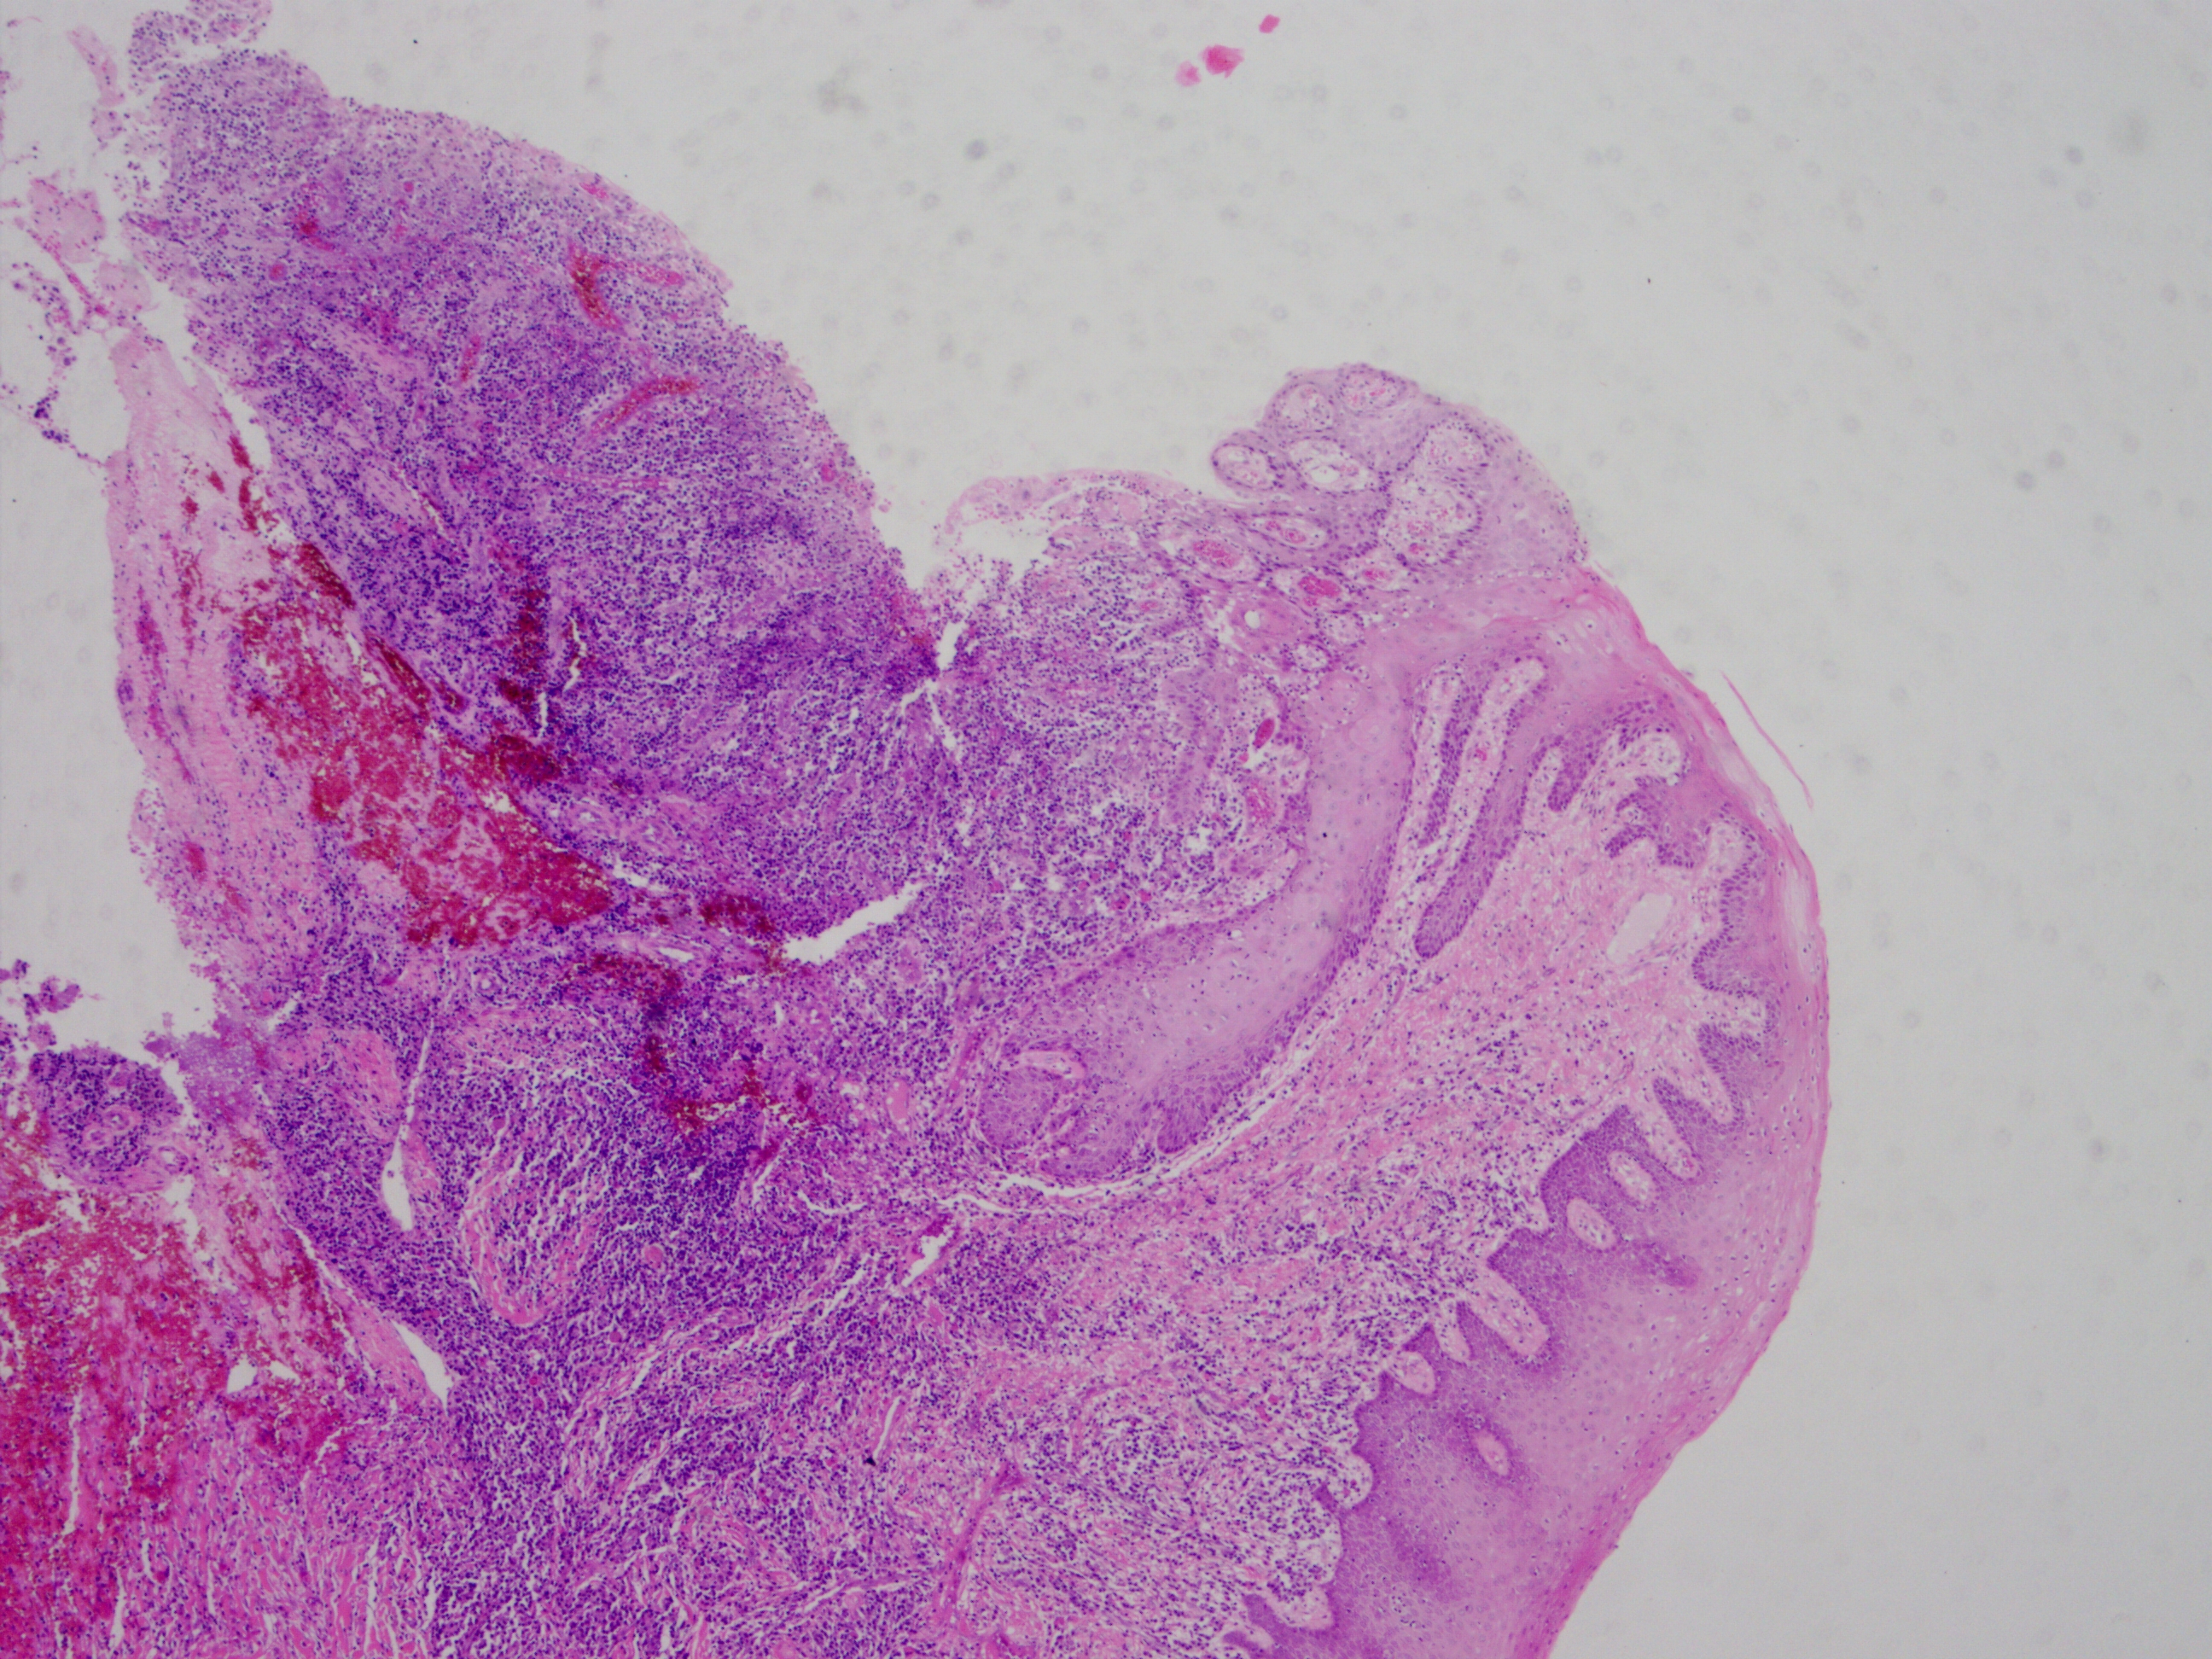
Figure 1. H&E, 4x objective.
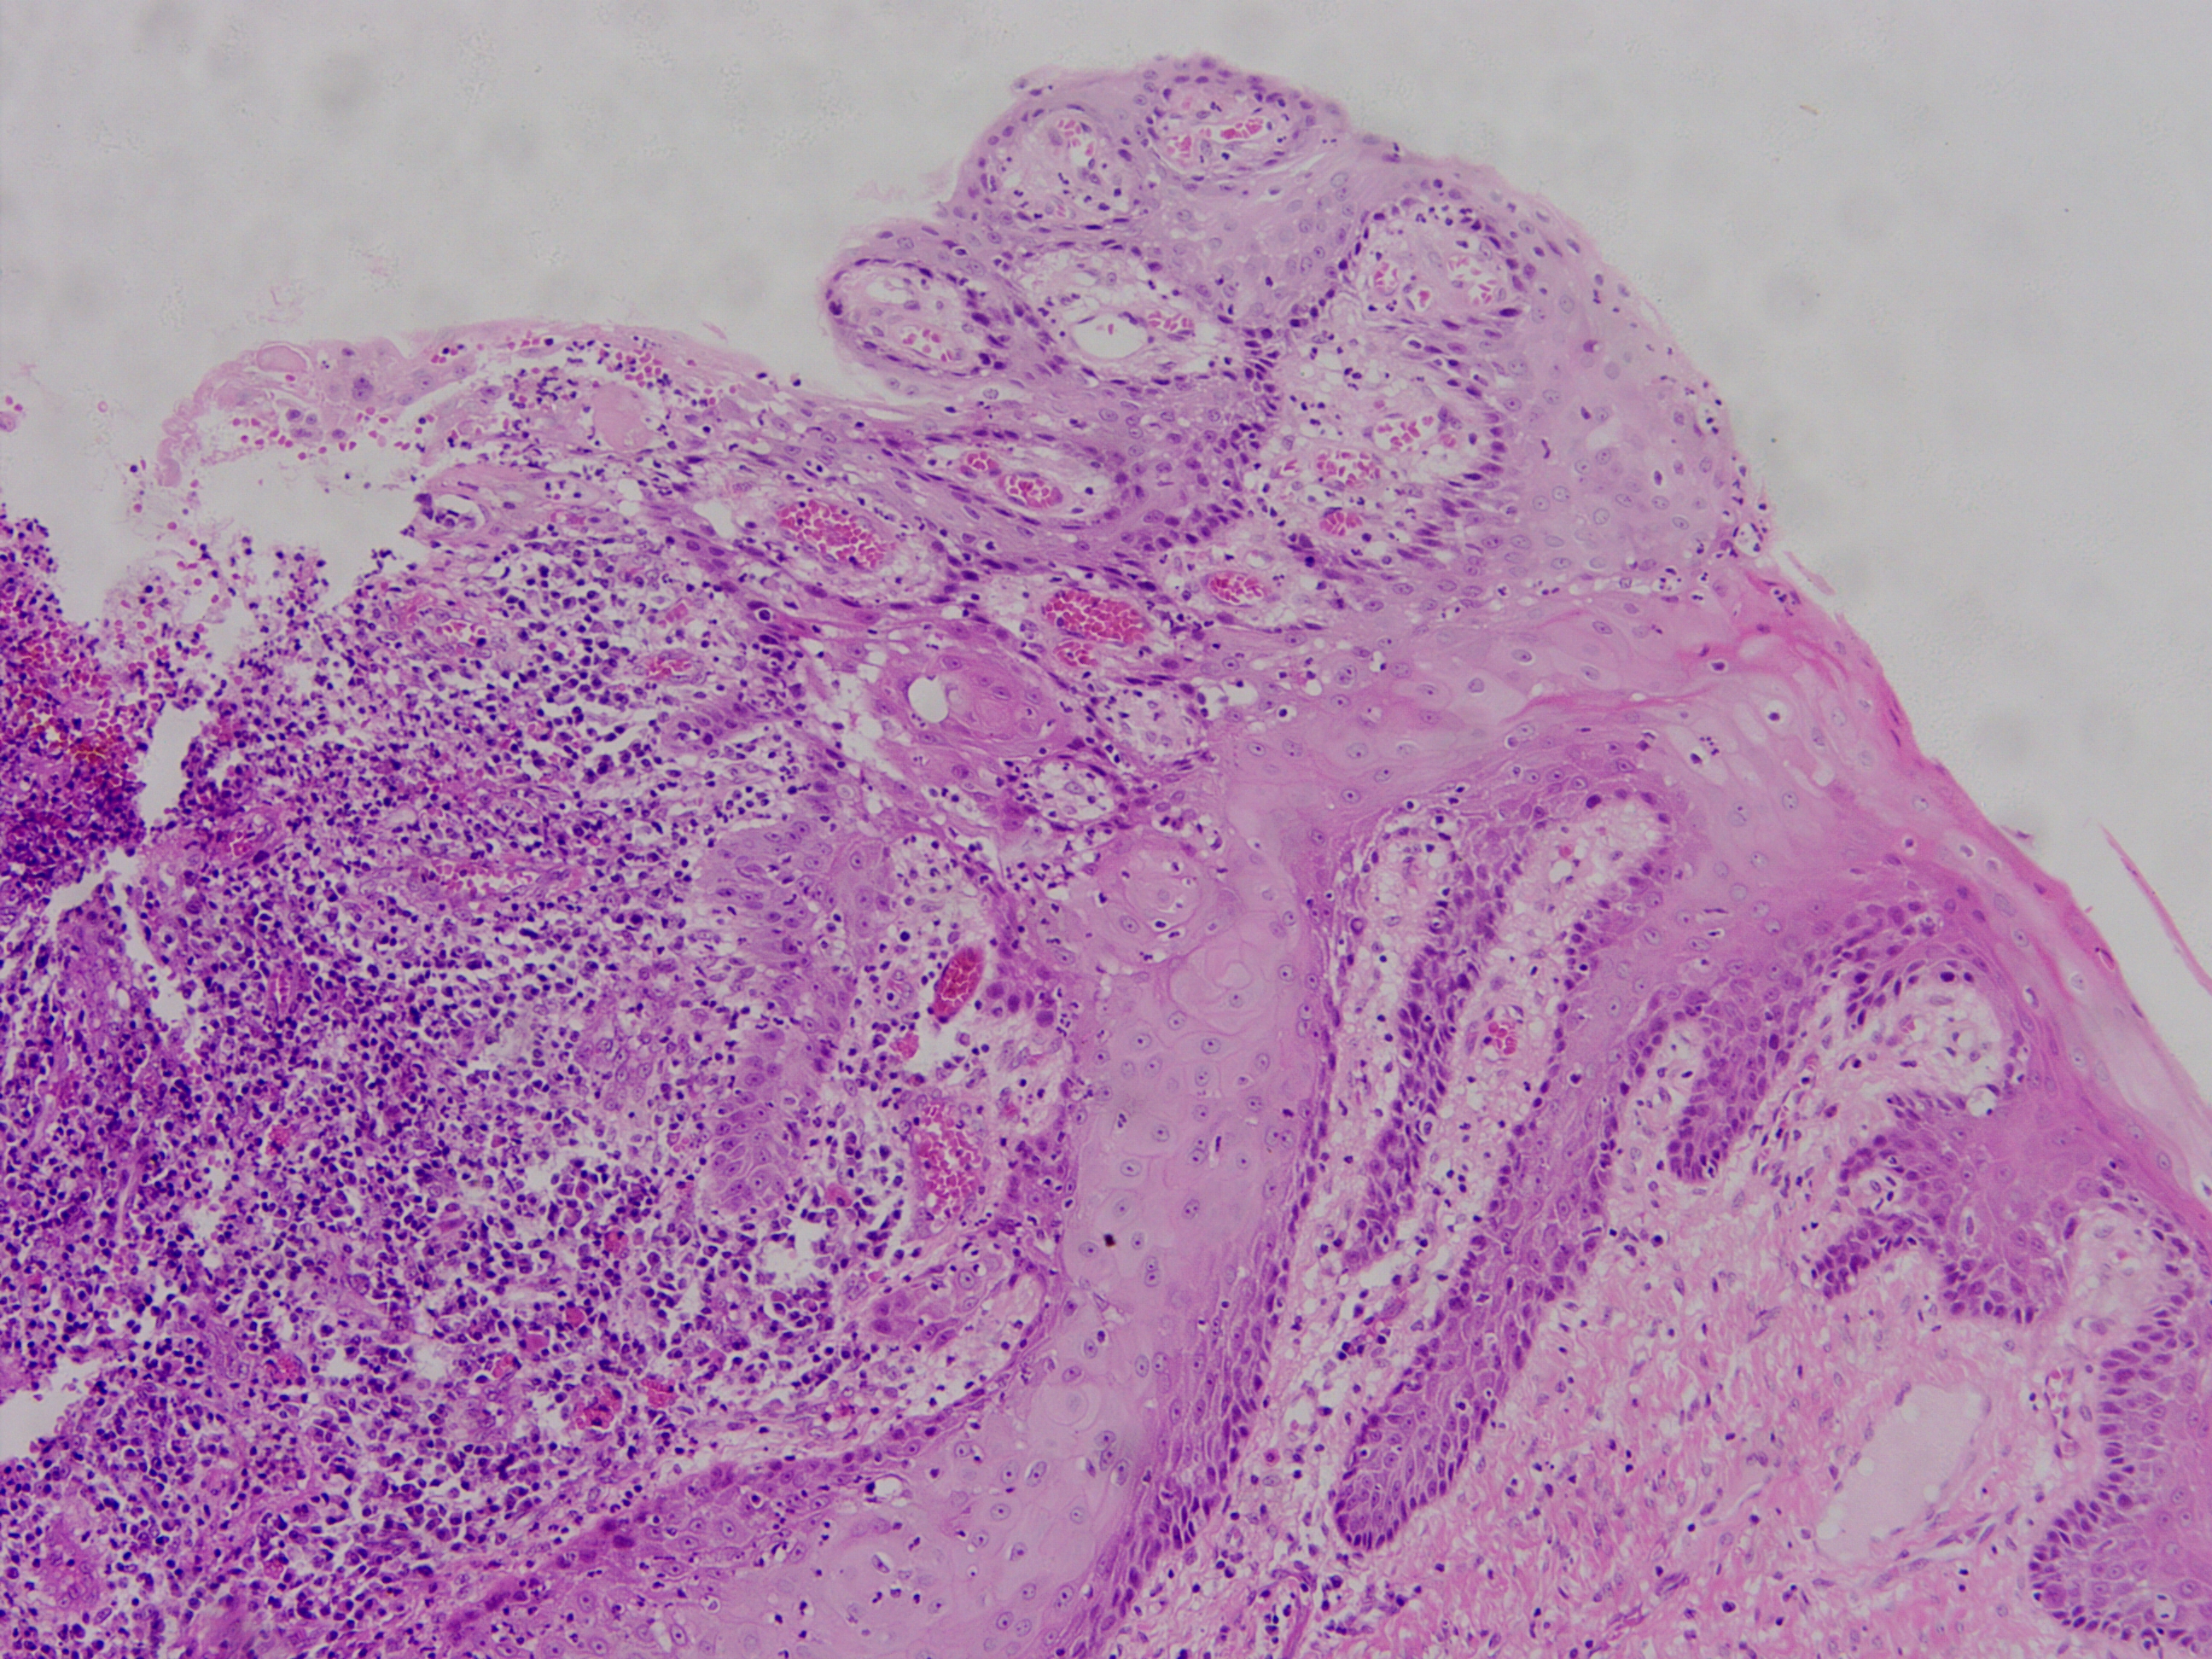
Figure 2. H&E, 10x objective.
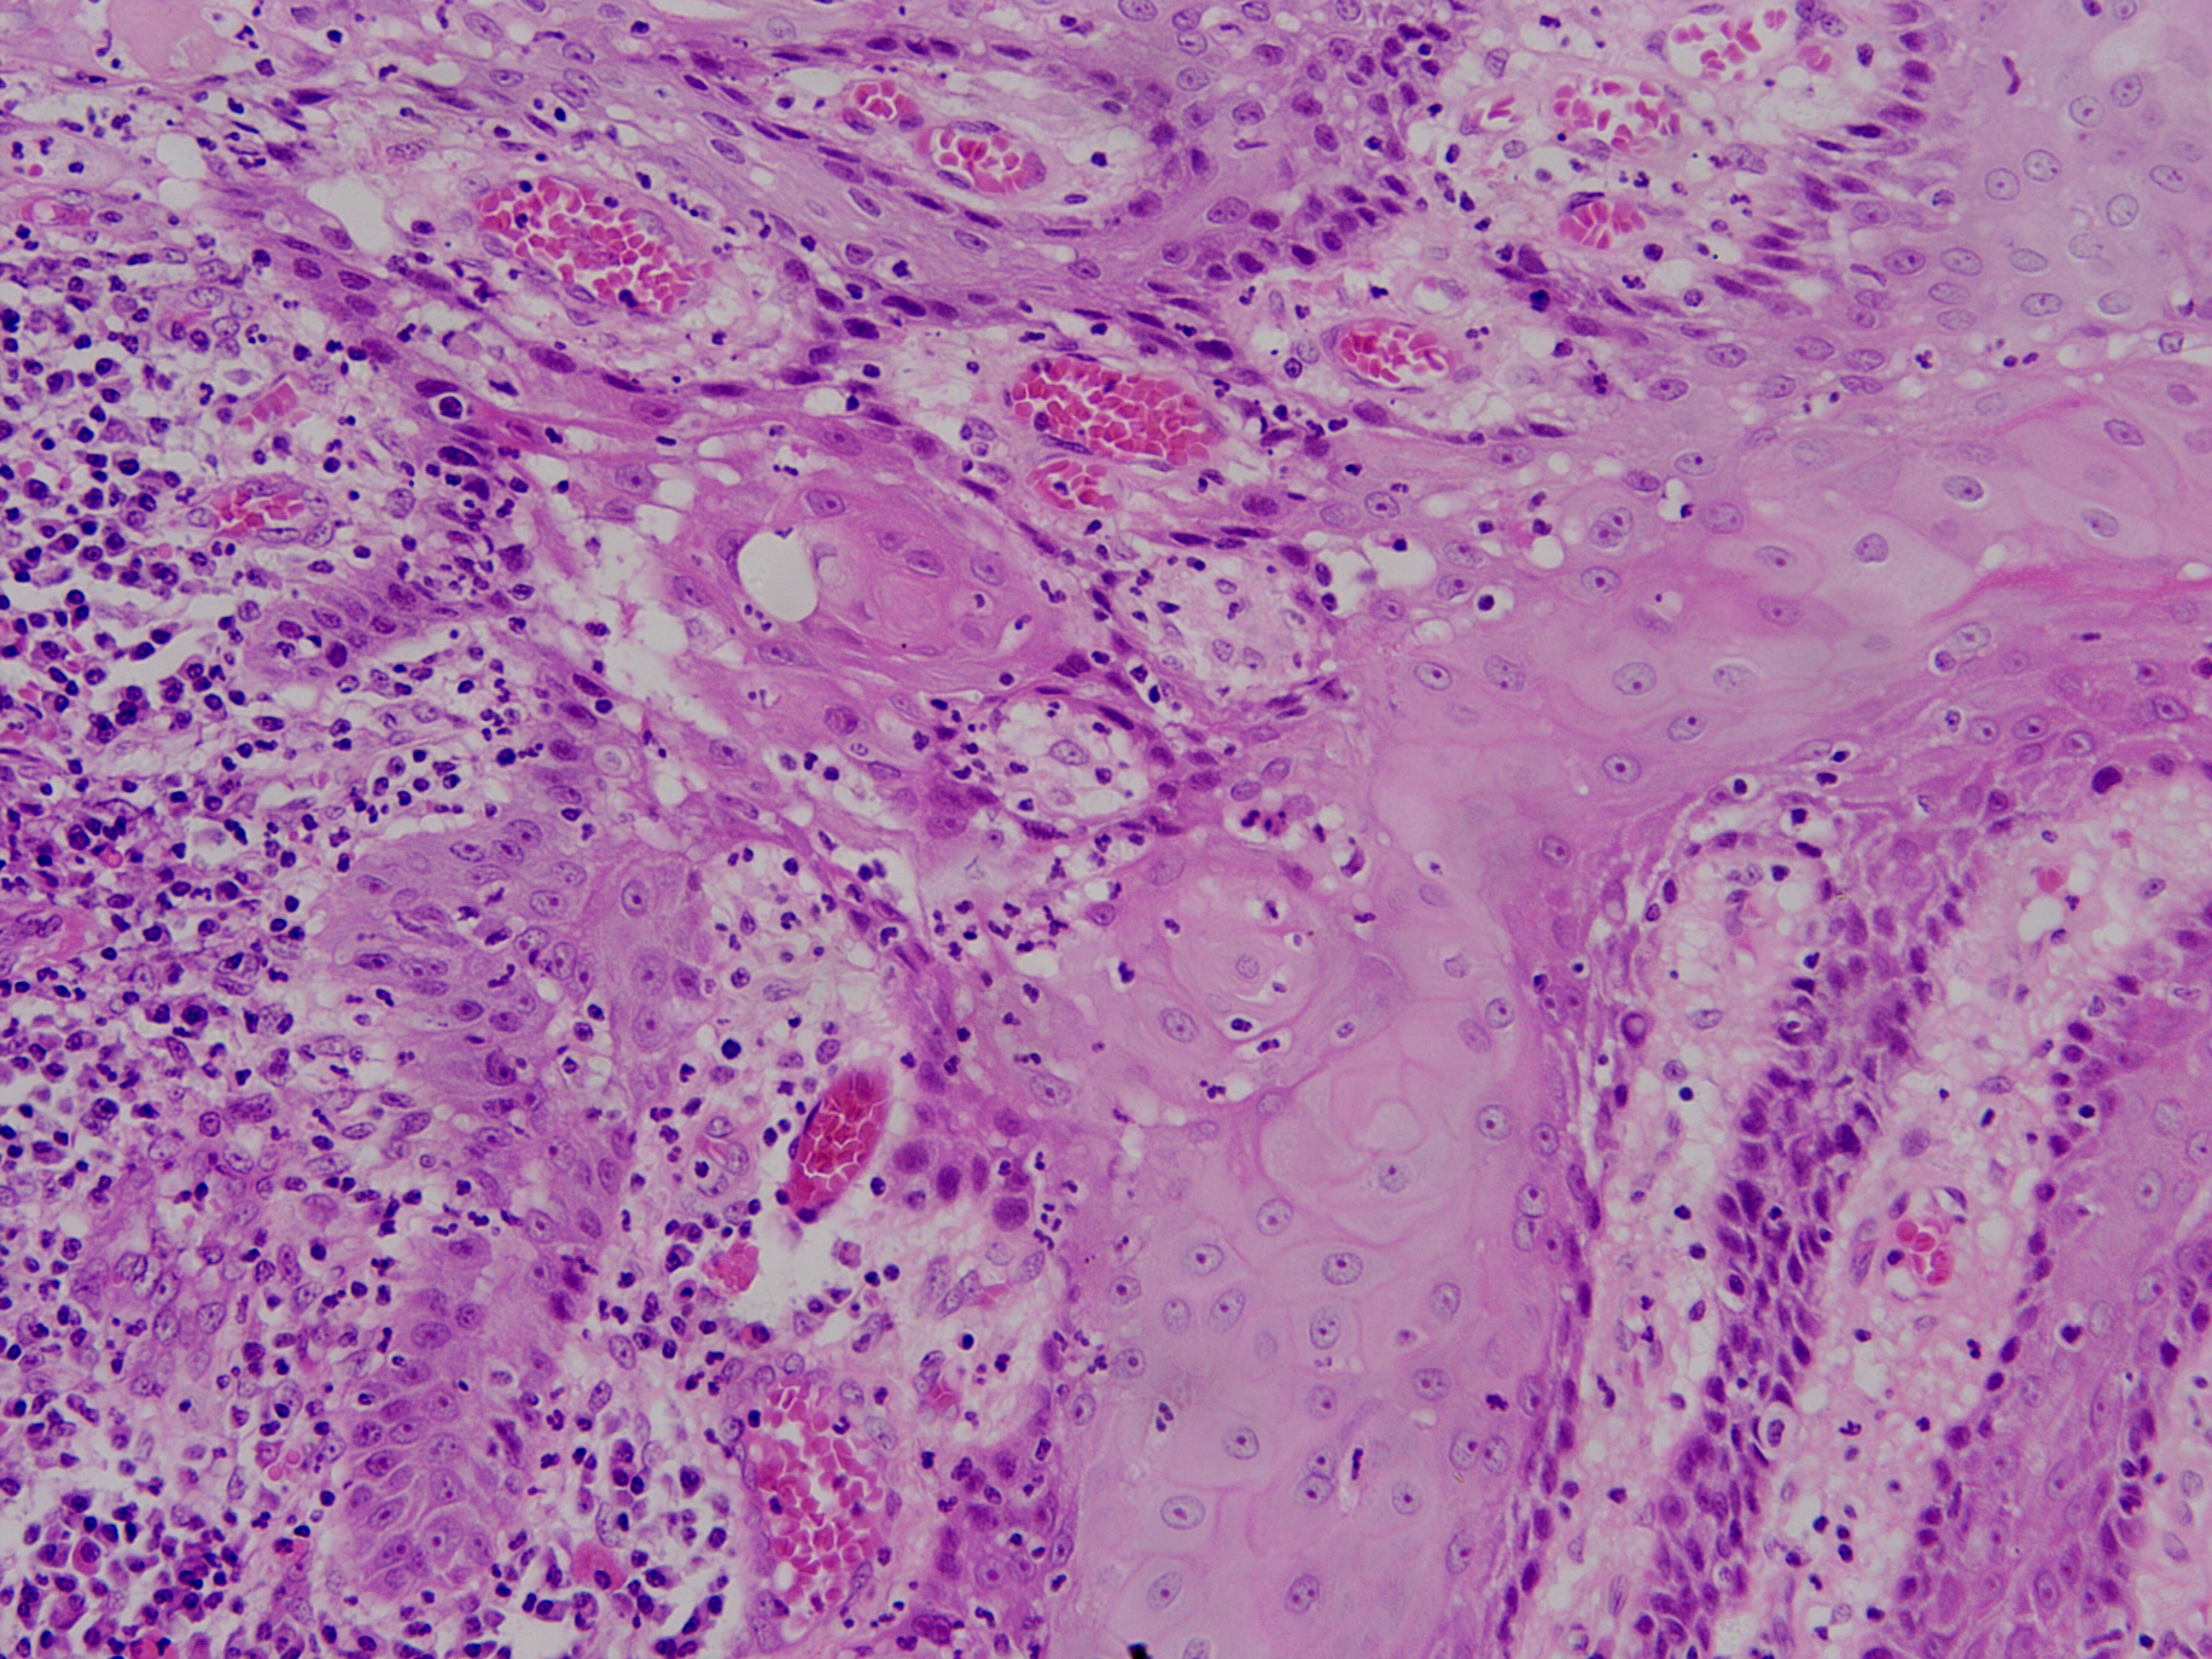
Figure 3. H&E, 20x objective.
Histology of a lesion of the gingiva or jaw (H&E). The pathologist photographed the tumor.
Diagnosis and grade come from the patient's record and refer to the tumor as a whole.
Diagnosis: squamous cell carcinoma
Histologic grade: moderately differentiated